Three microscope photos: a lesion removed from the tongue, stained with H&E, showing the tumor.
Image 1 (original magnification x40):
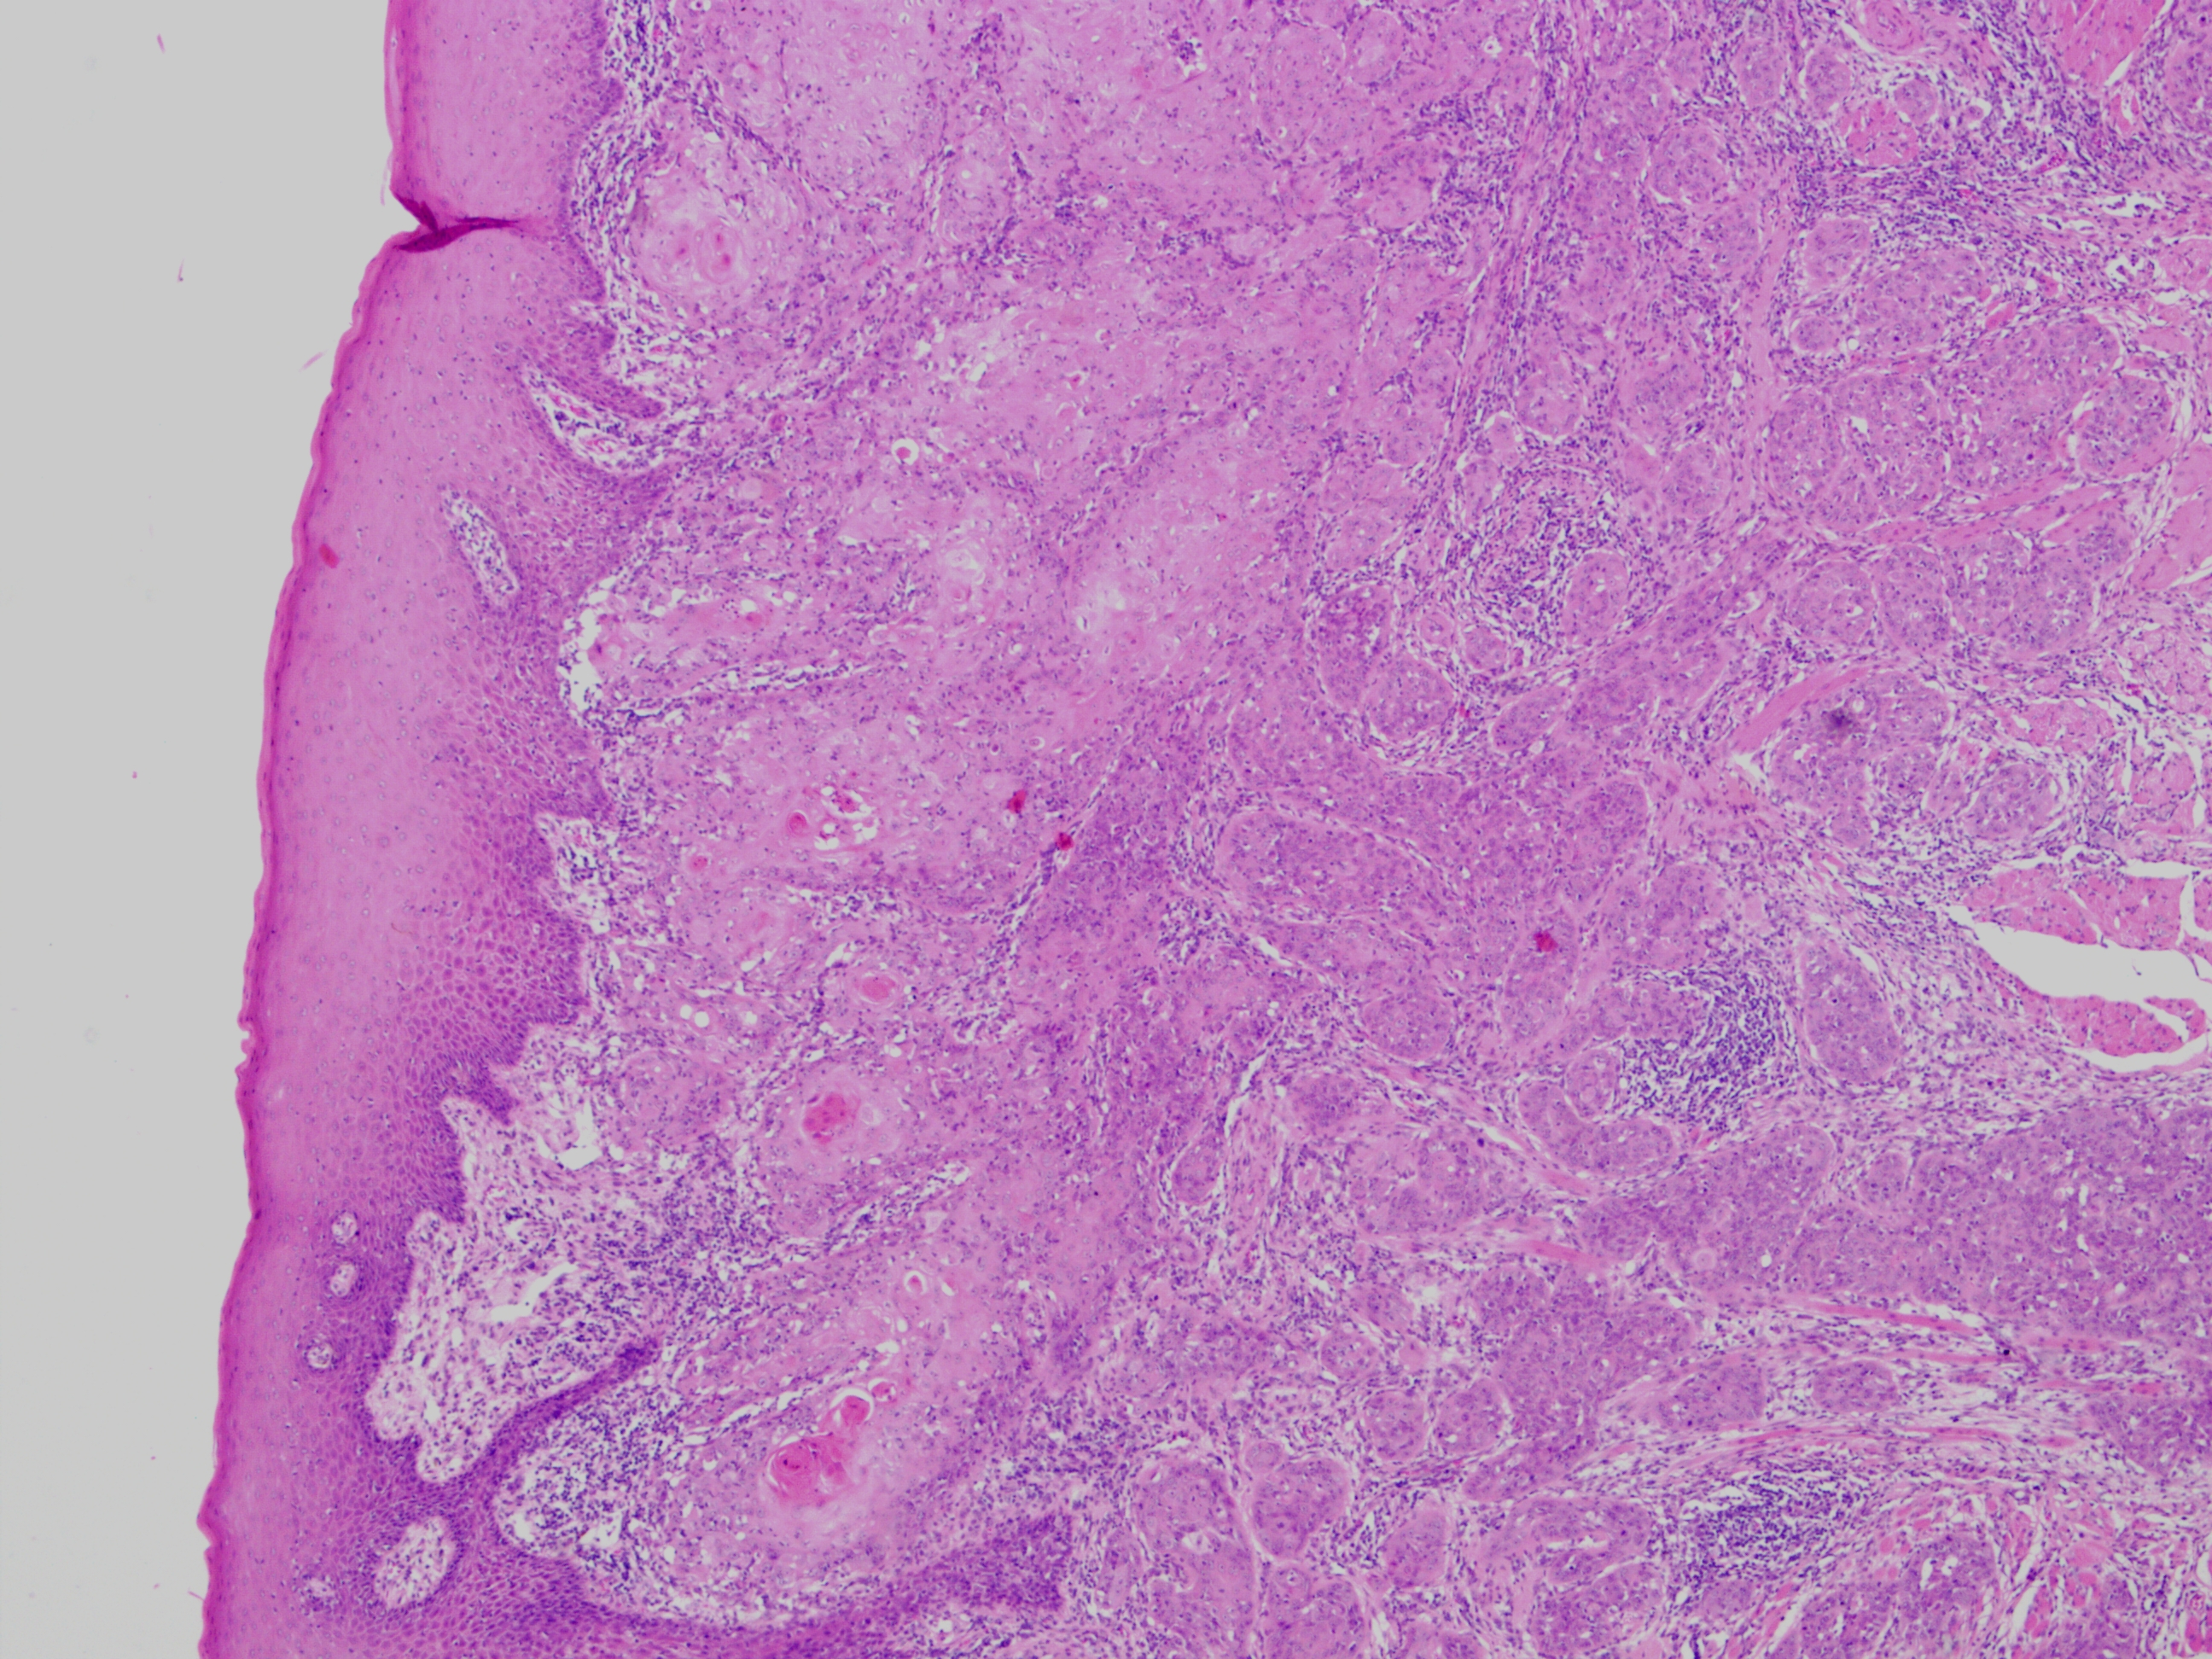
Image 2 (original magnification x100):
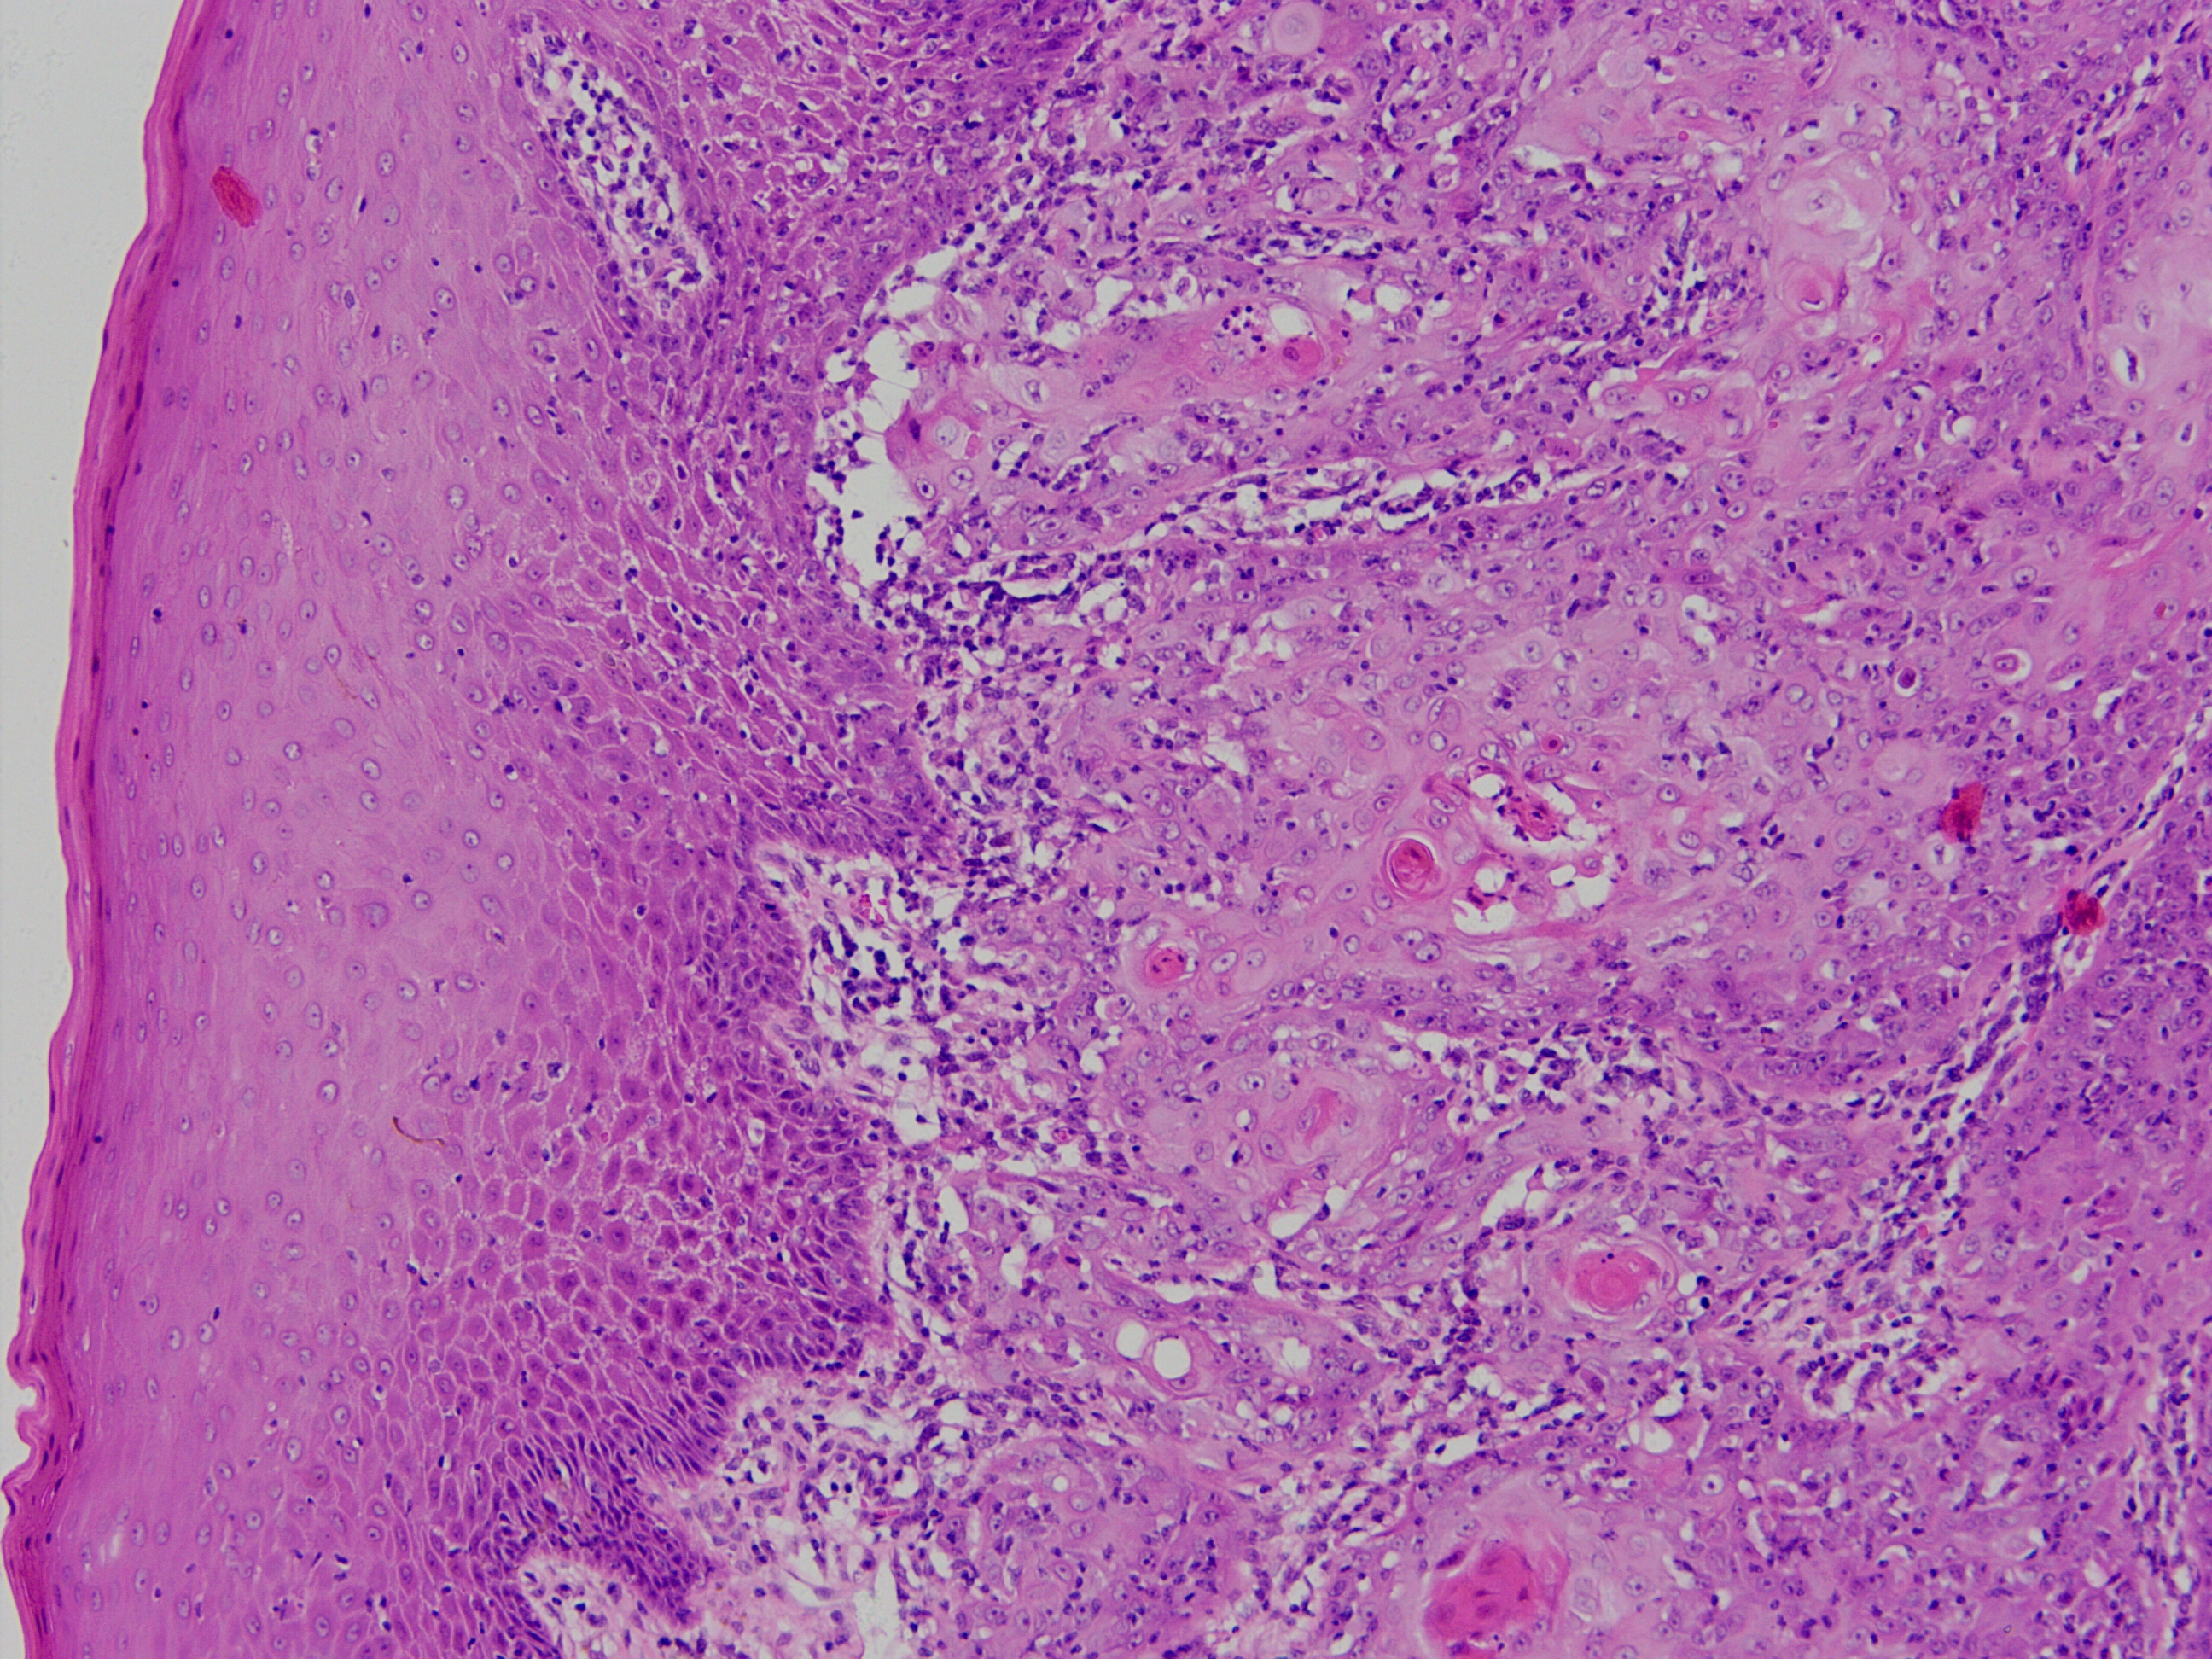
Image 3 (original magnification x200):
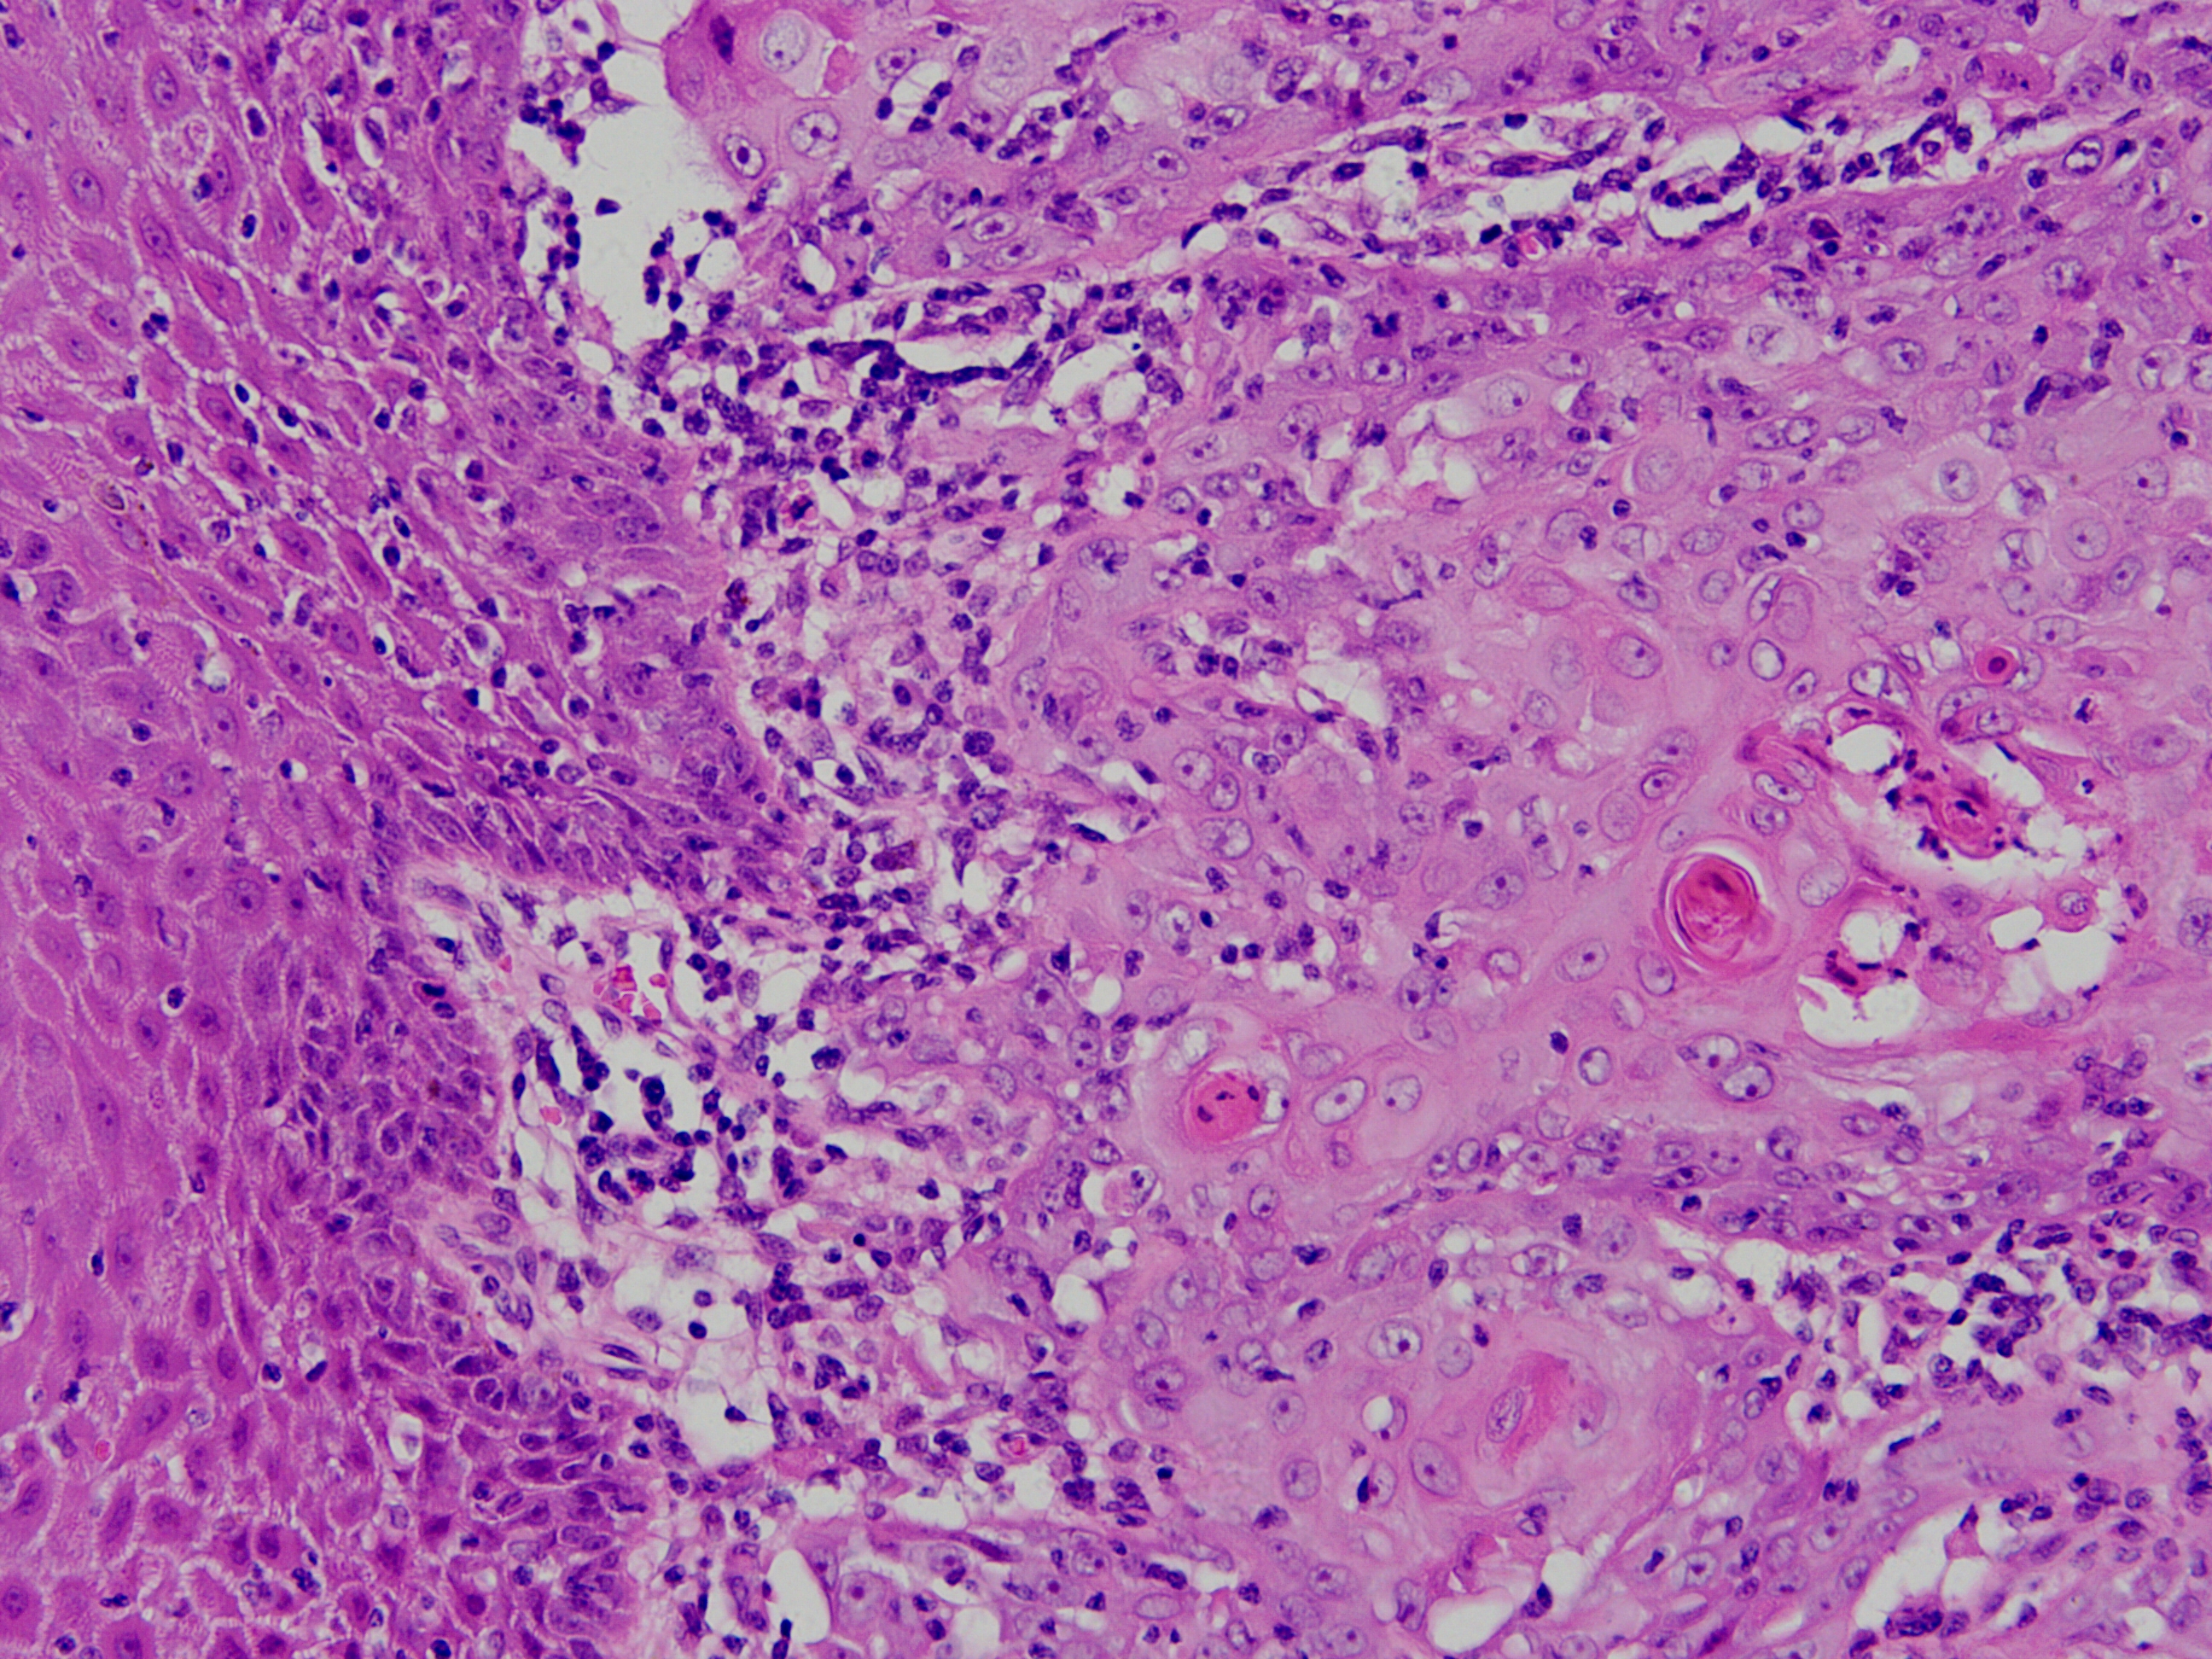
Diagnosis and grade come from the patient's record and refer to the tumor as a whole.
The diagnosis is squamous cell carcinoma (SCC), moderately differentiated.